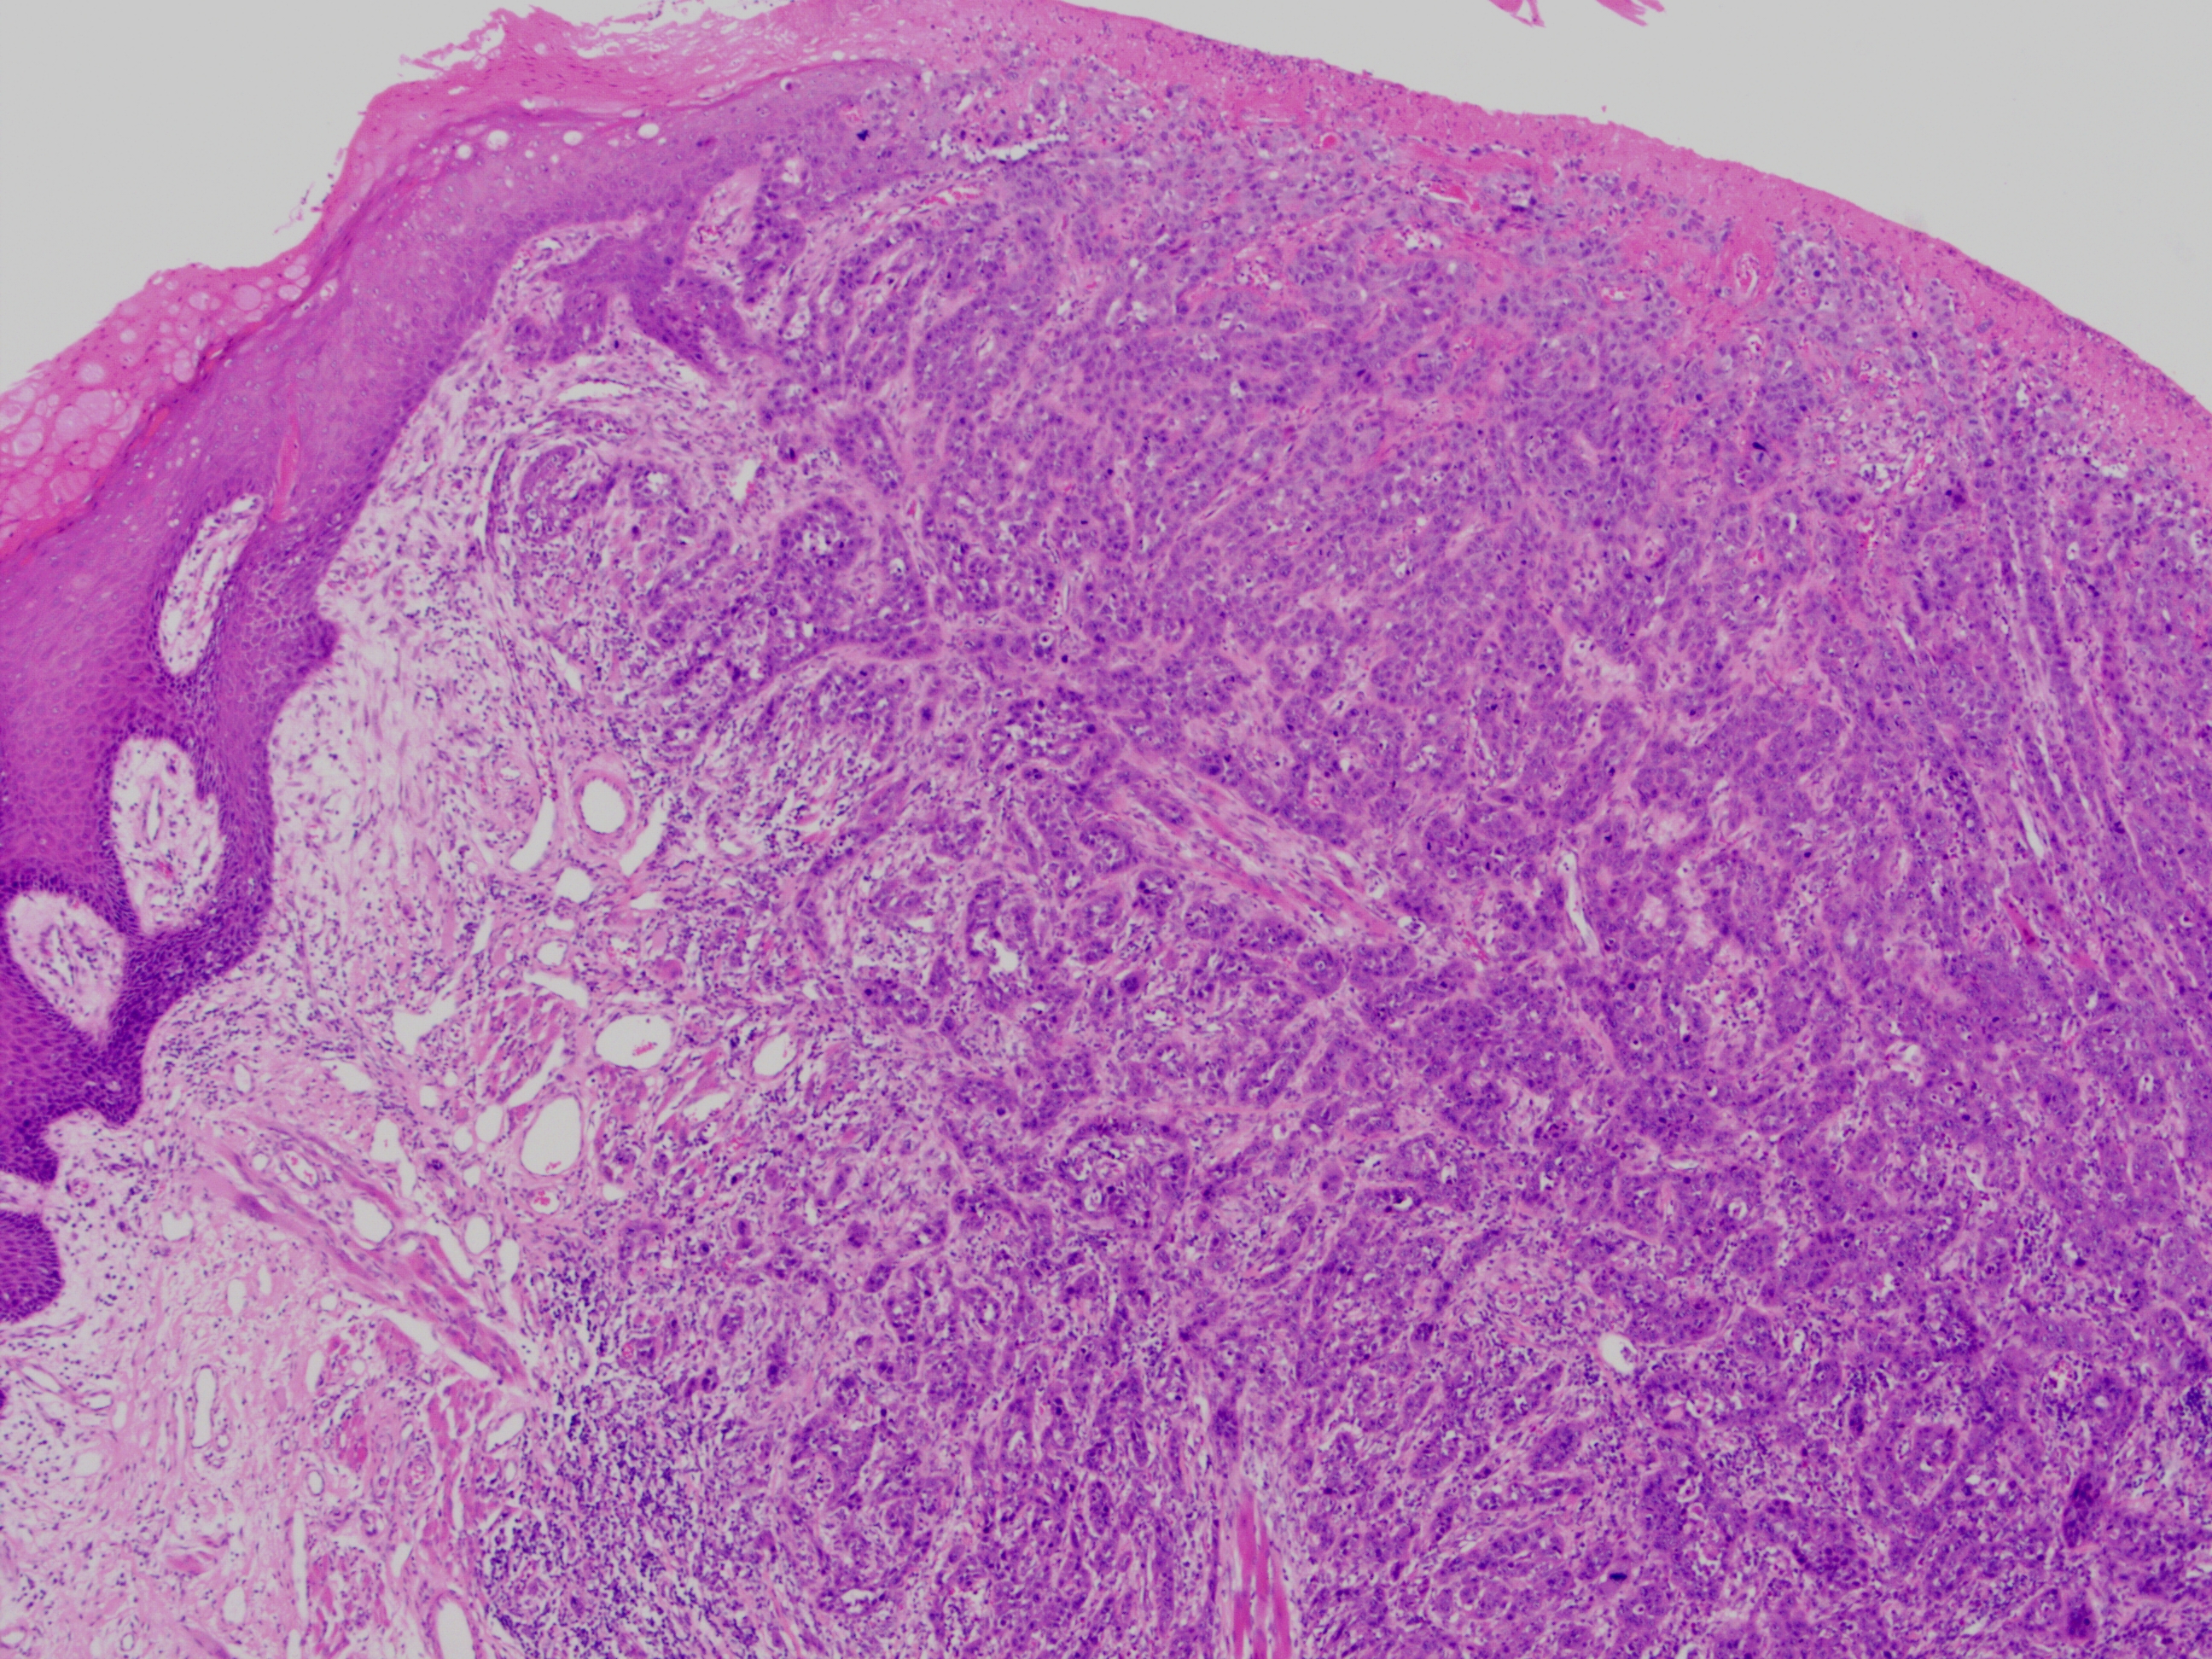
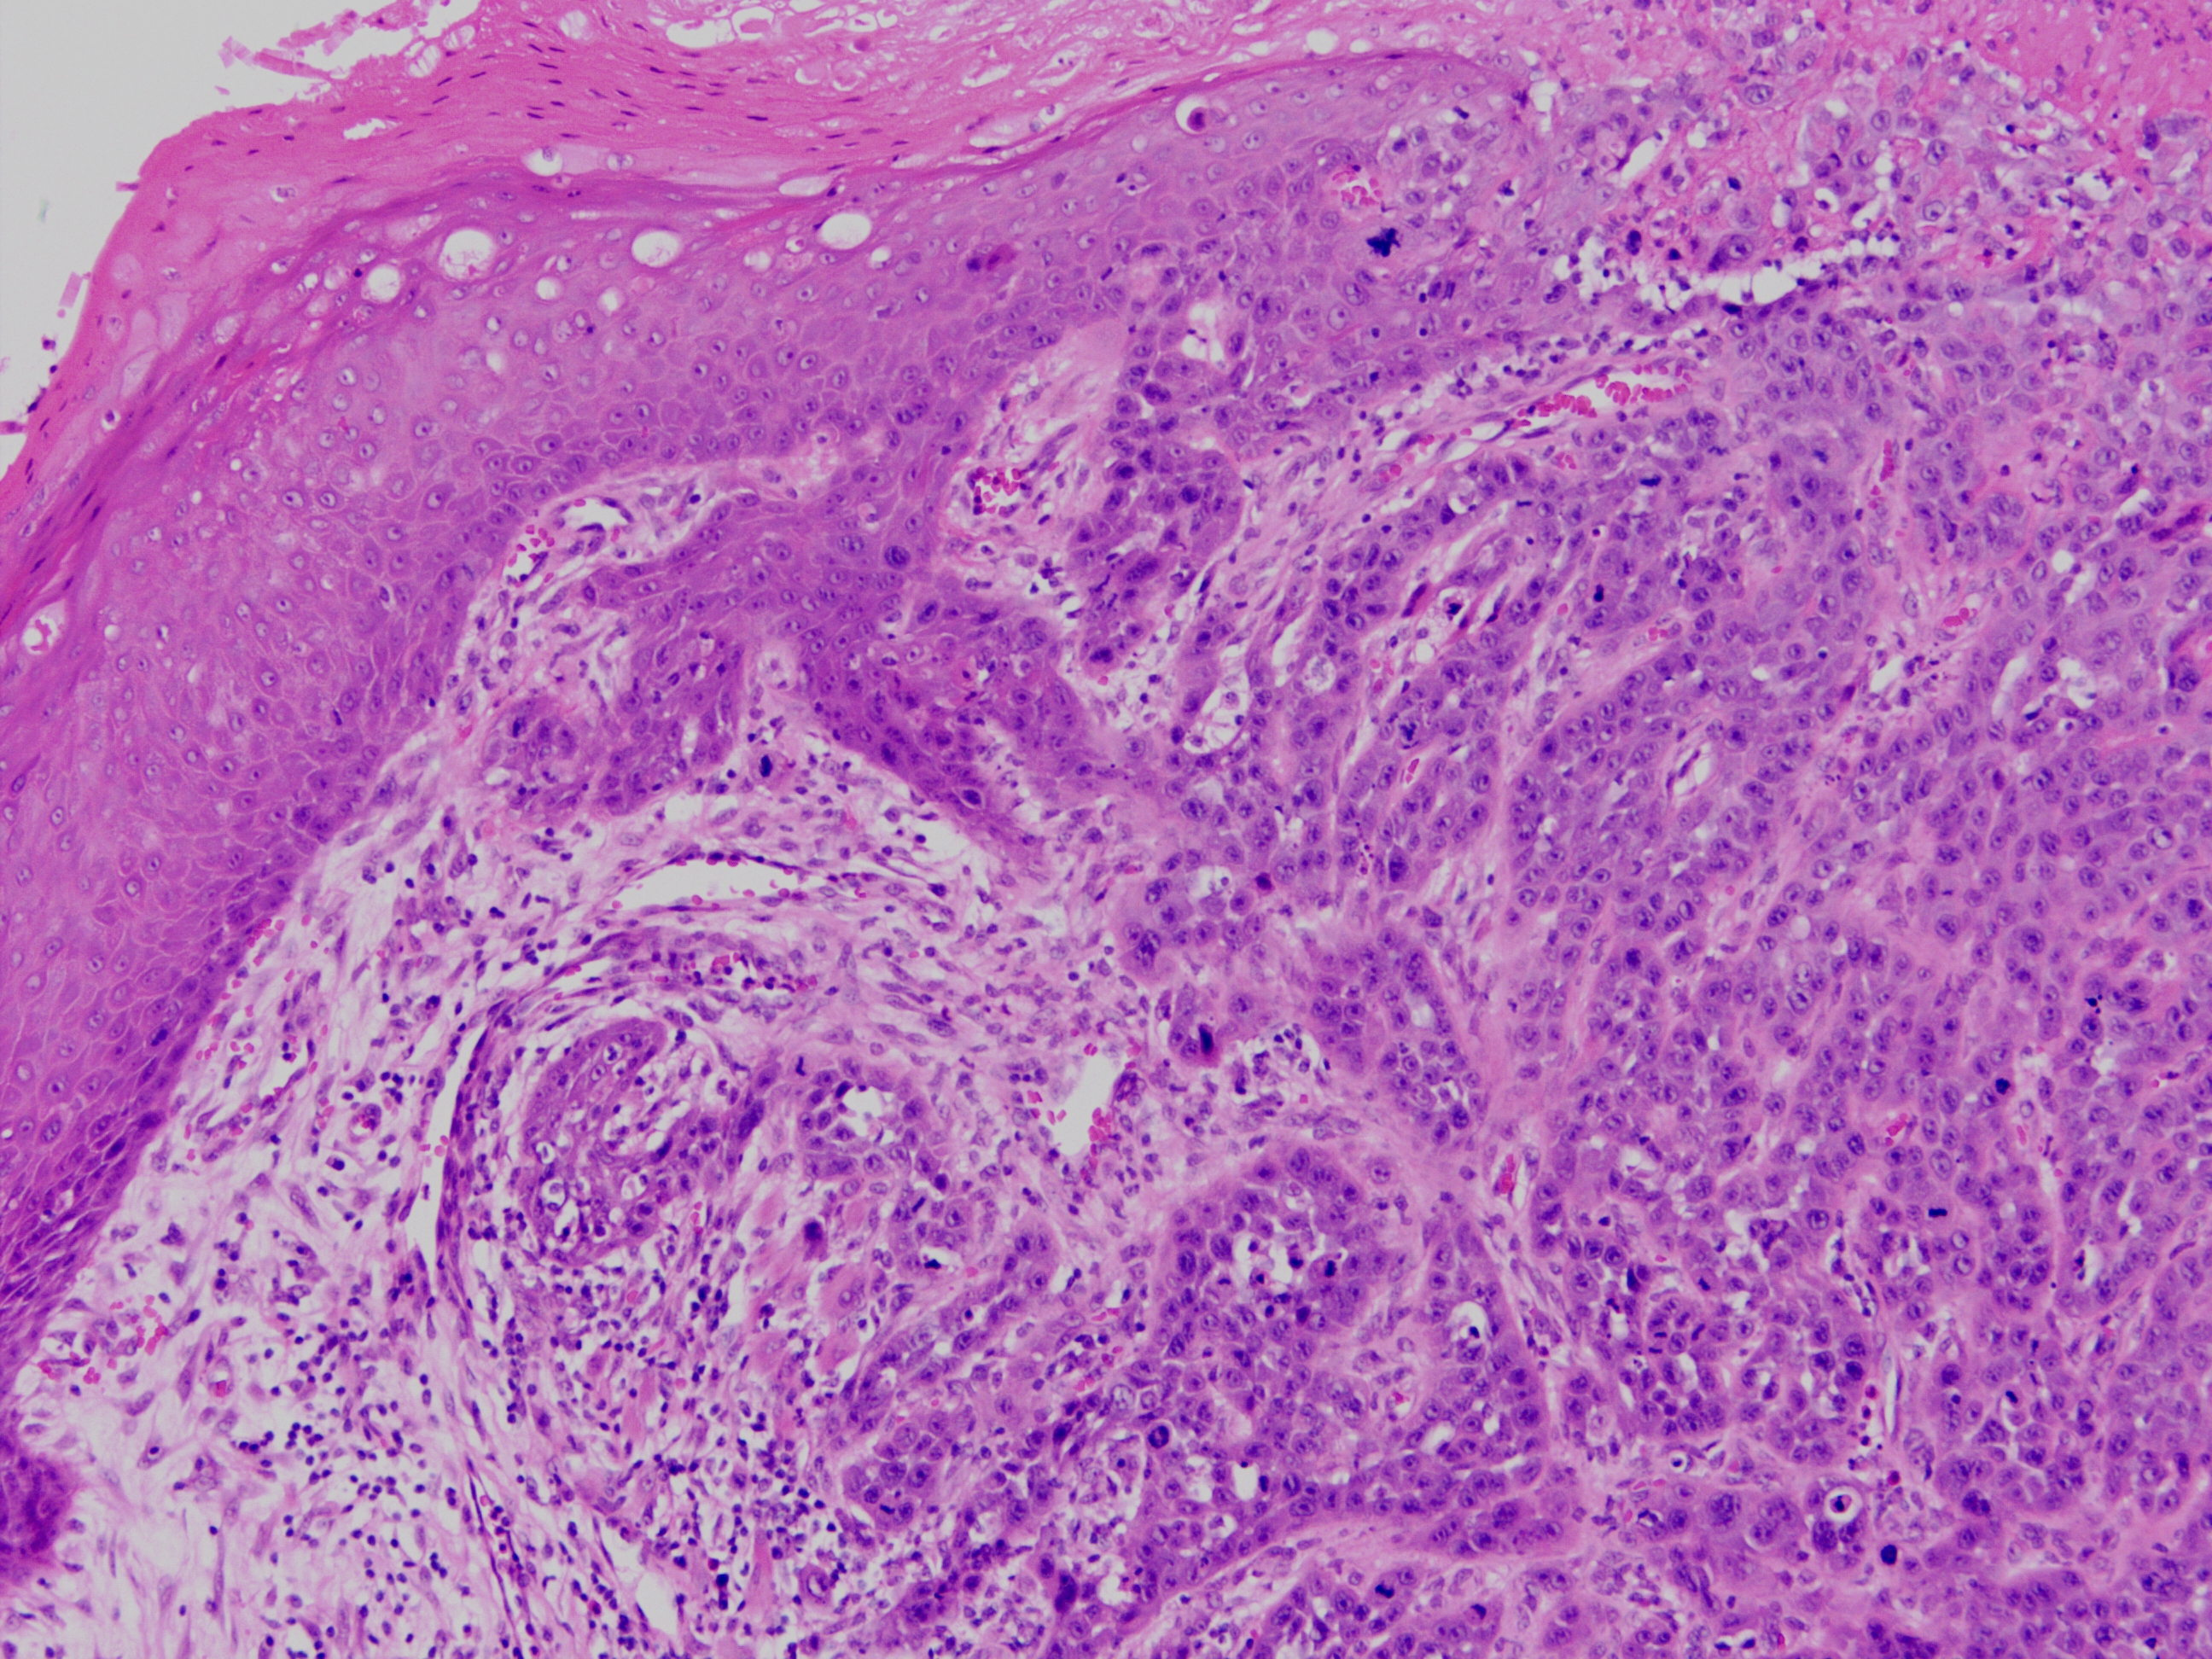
Paraffin section from the tongue, H&E: two microscope photos from the lesion.
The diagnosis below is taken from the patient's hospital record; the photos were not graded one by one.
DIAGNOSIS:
Oral squamous cell carcinoma, moderately differentiated.